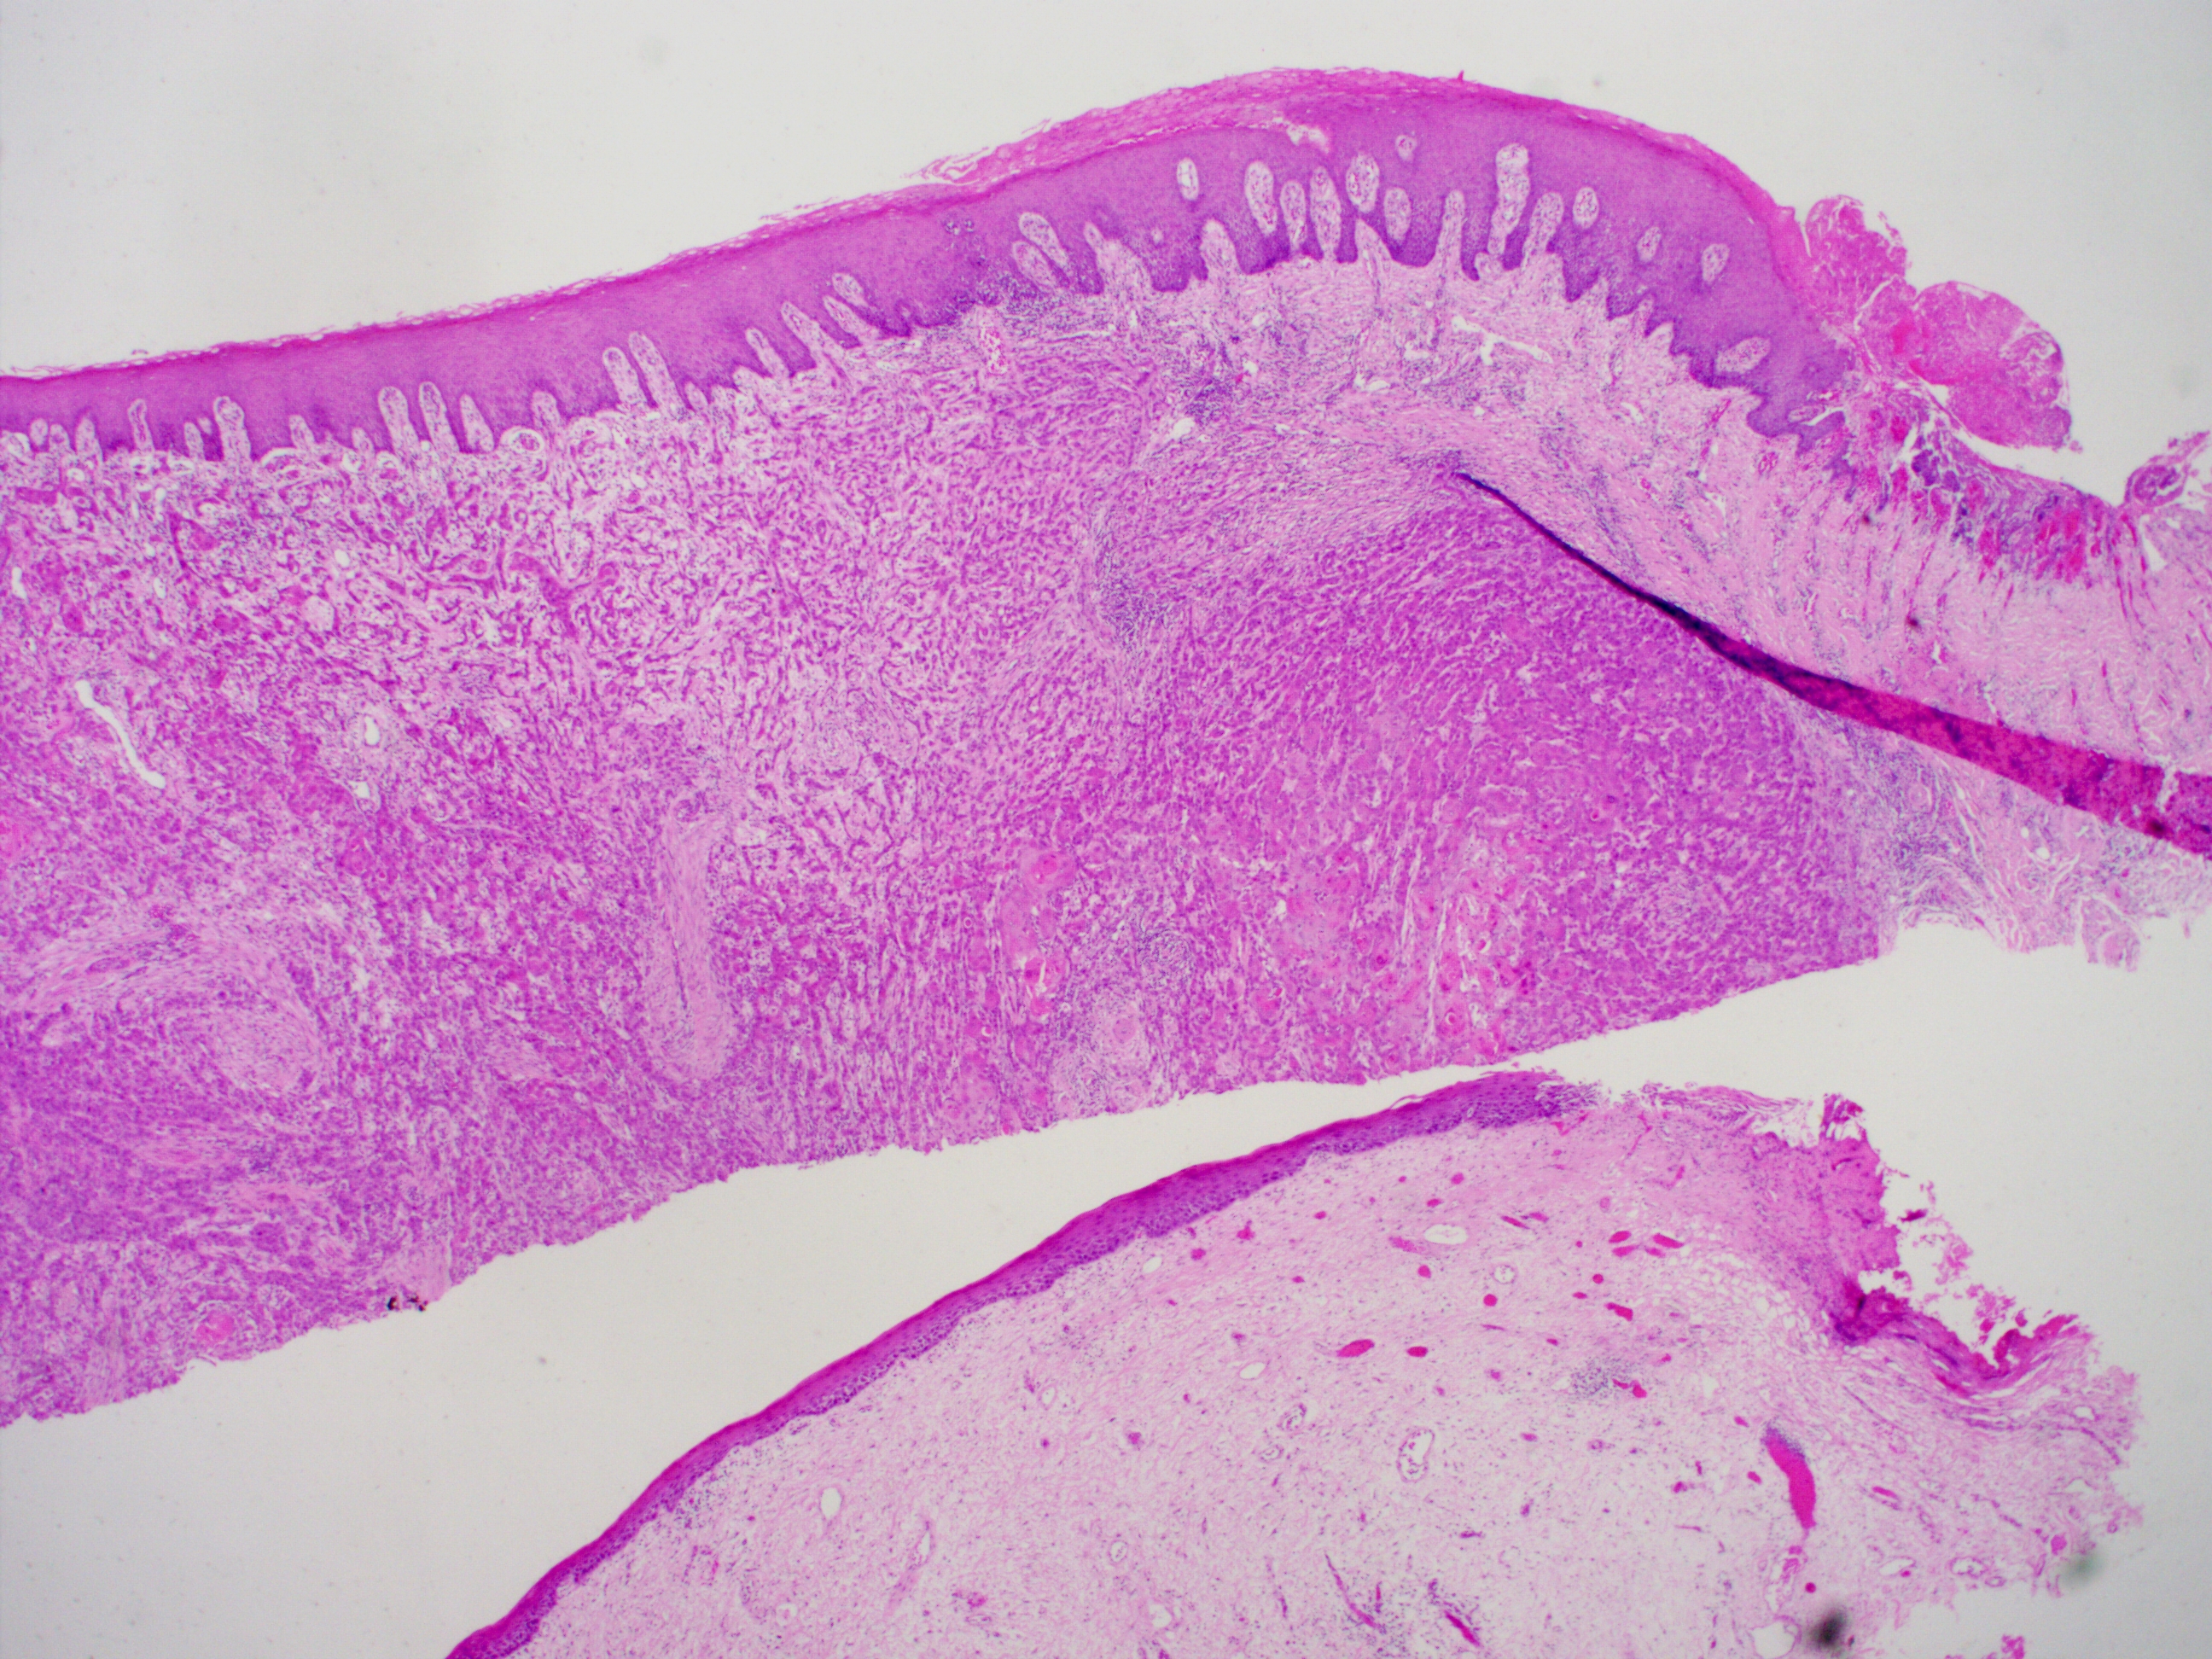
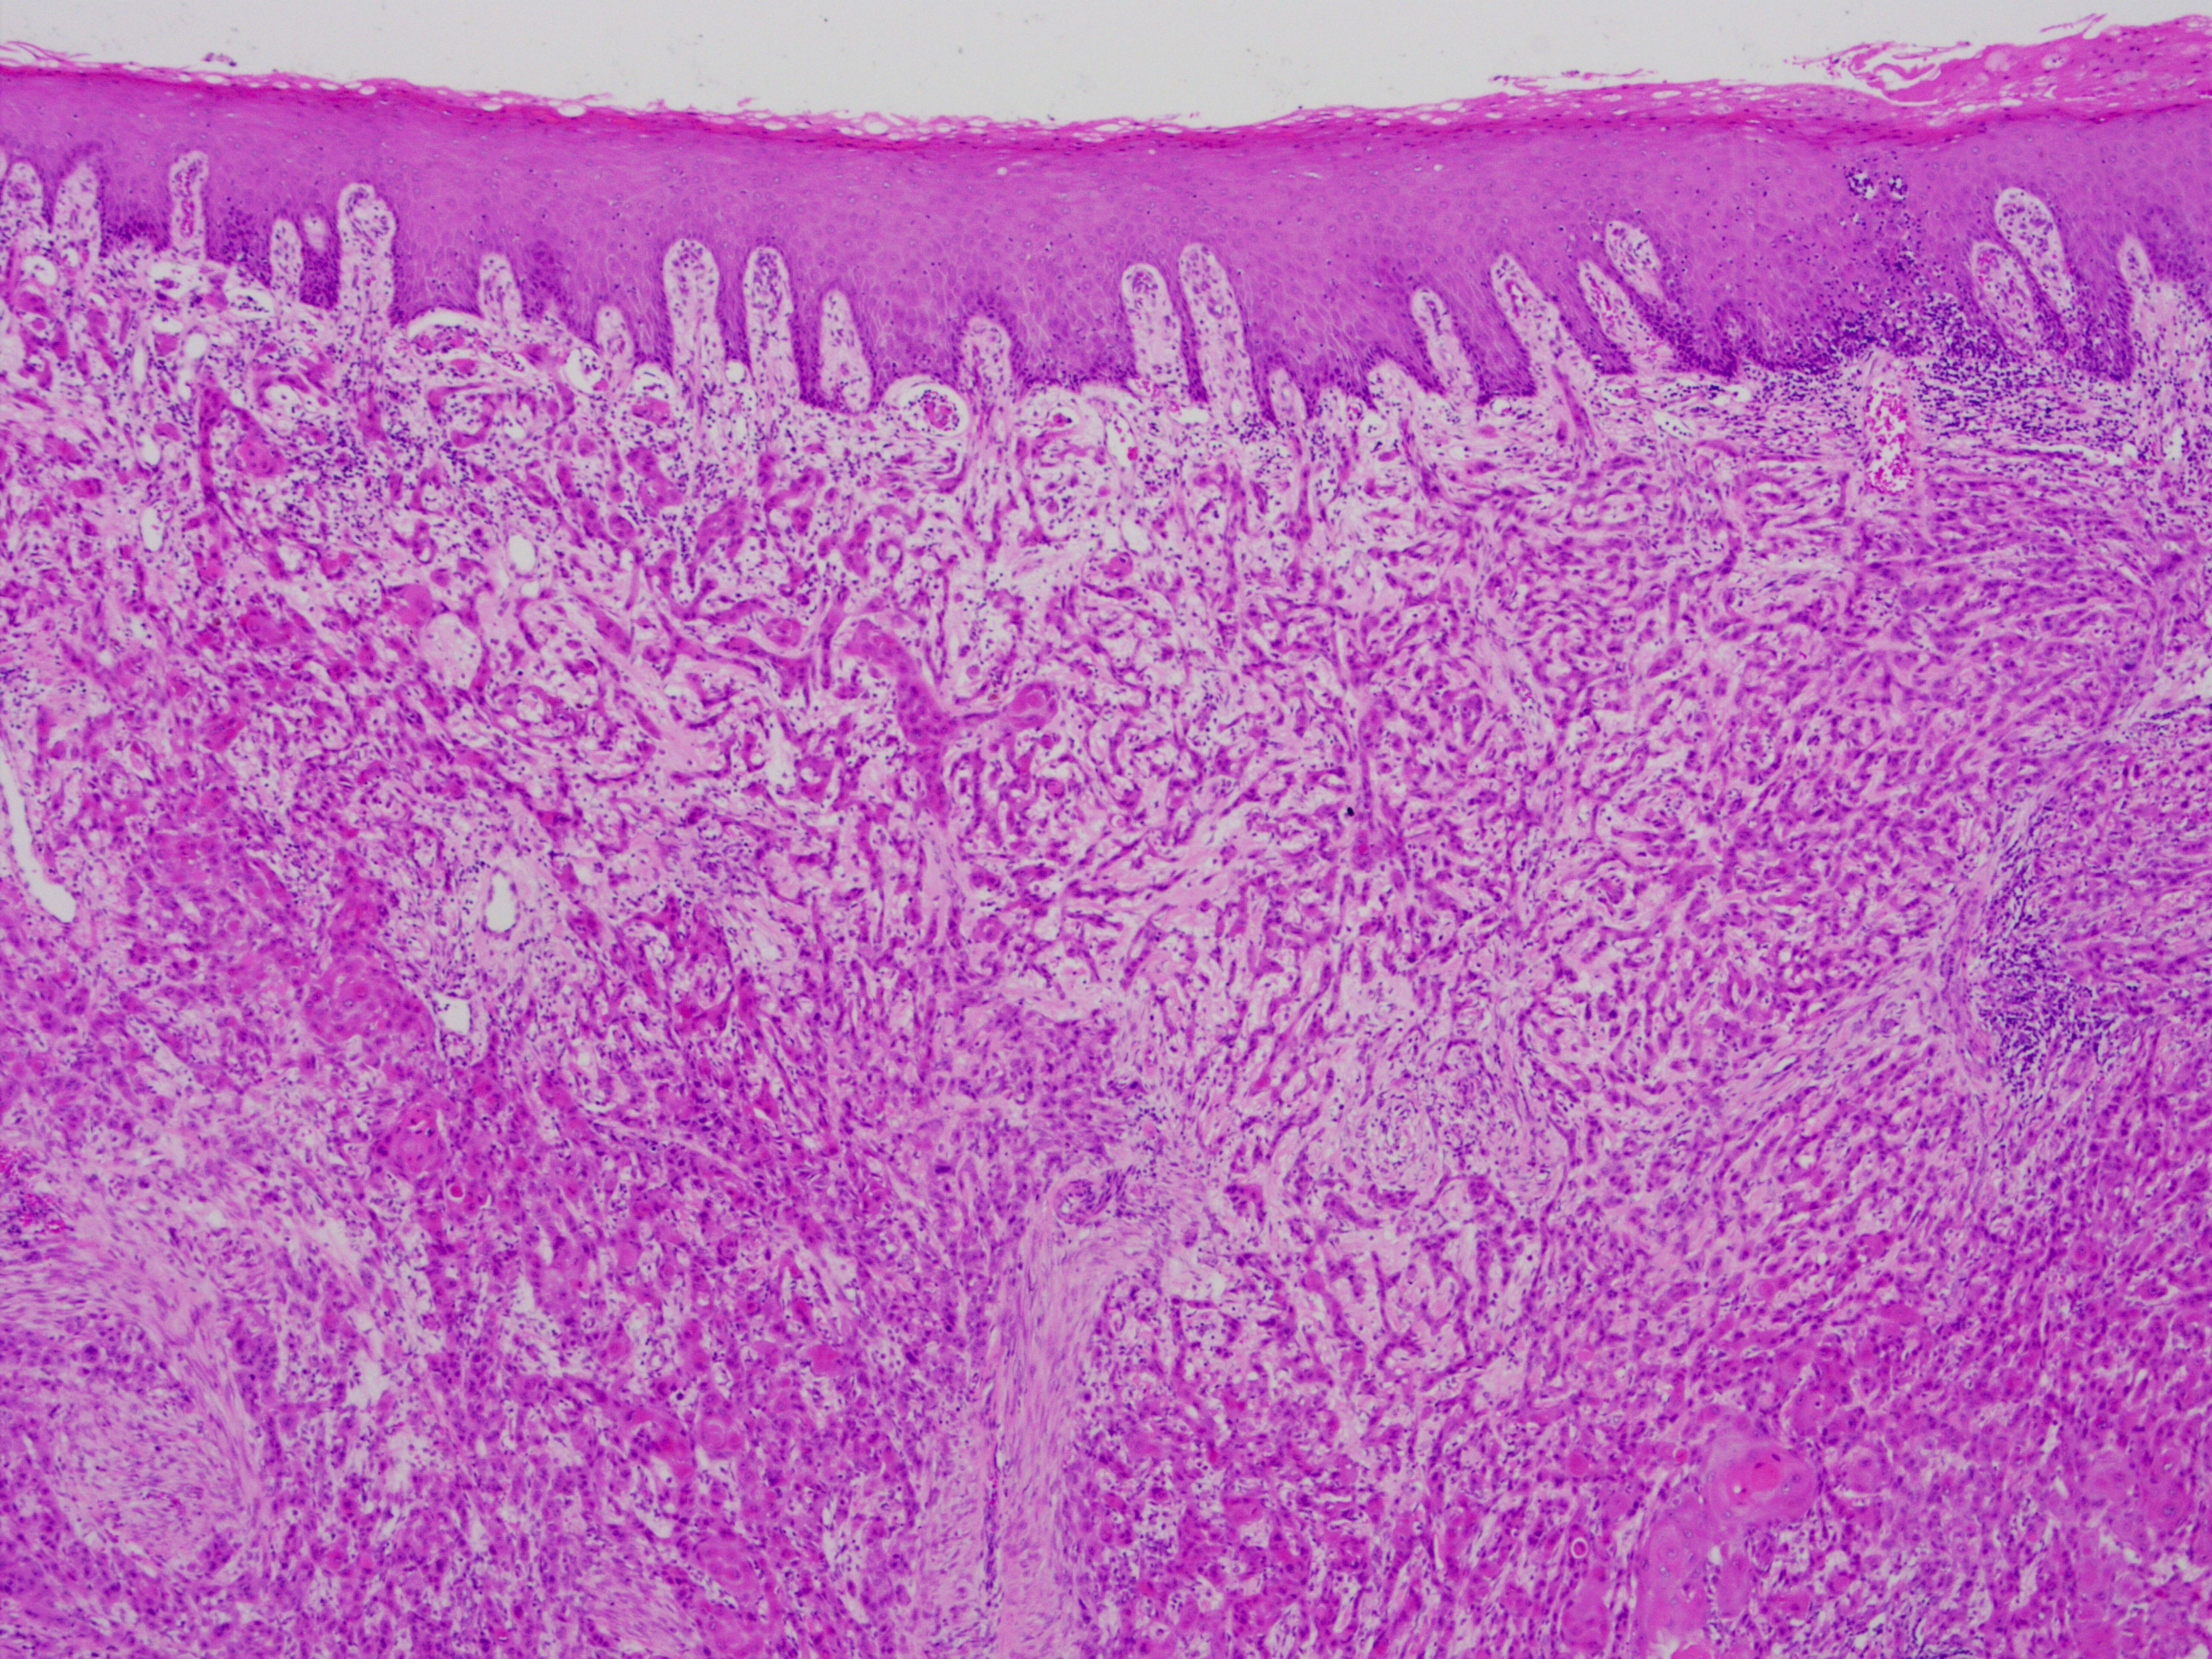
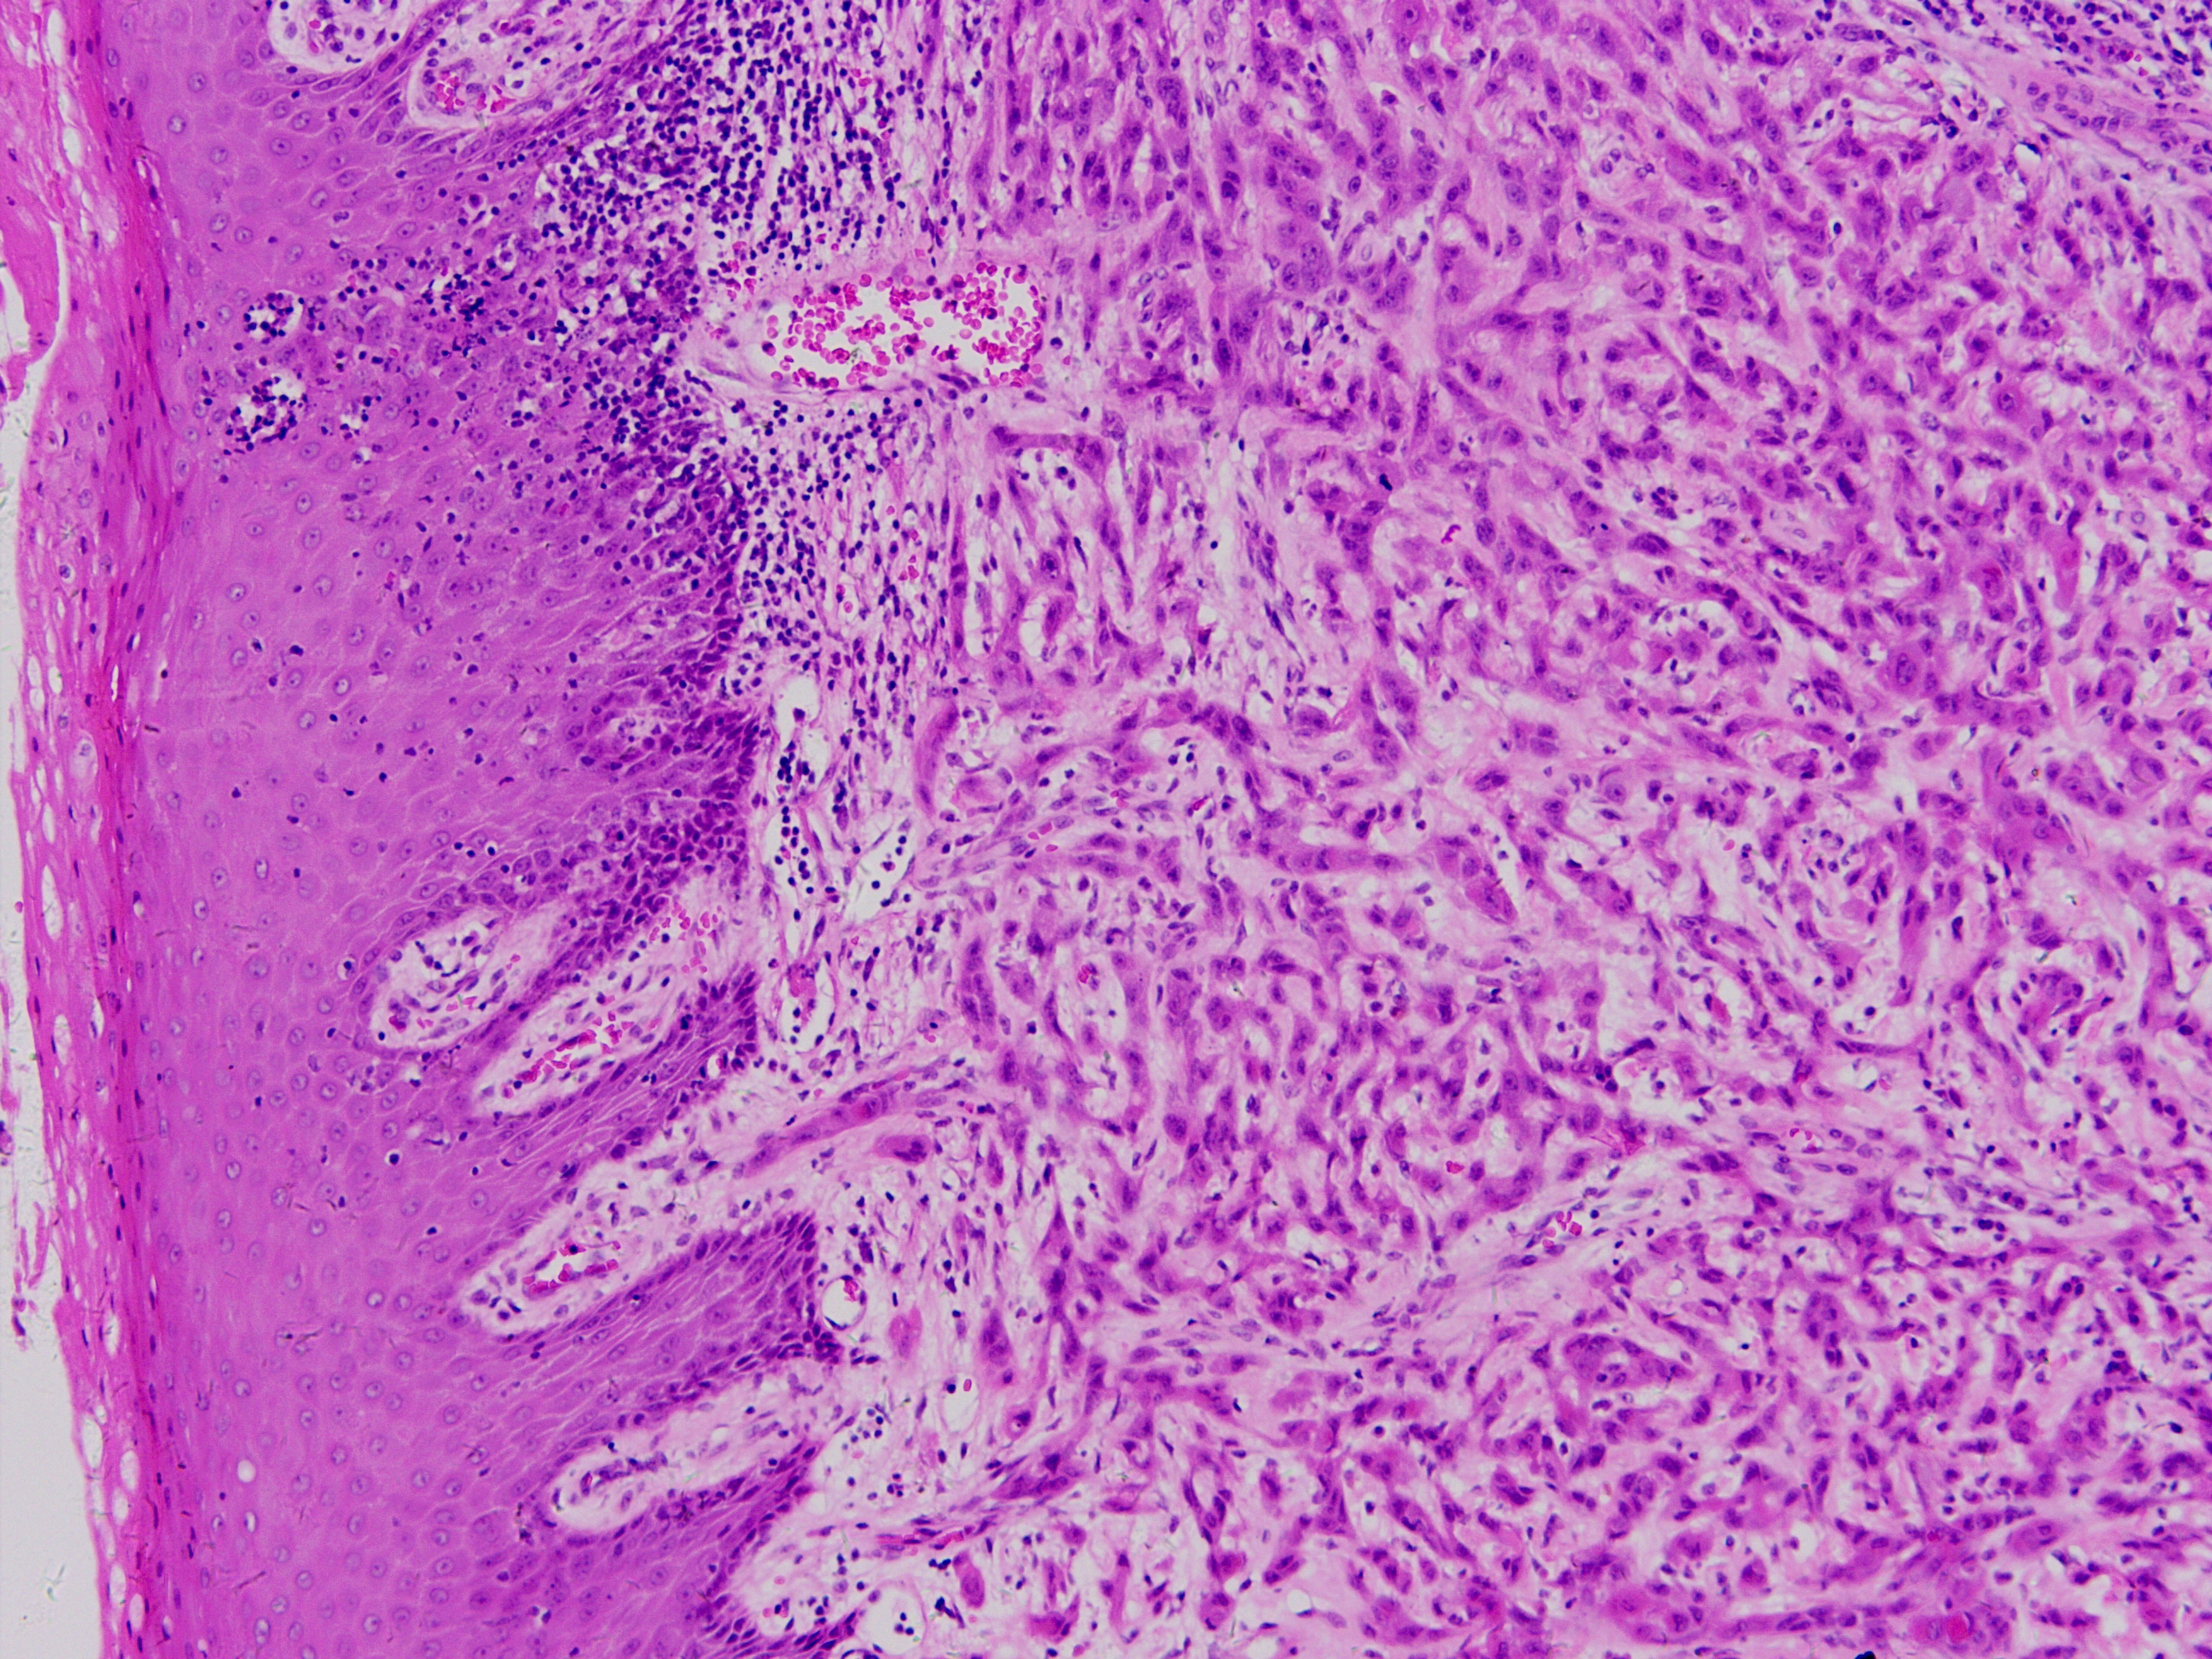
Three views of one area using 2x, 4x and 10x objectives, in that order: a lesion removed from the gingiva or jaw, stained with H&E, showing the lesion.
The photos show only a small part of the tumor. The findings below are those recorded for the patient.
Diagnosis: squamous cell carcinoma
Histologic grade: moderately differentiated
Vascular invasion: not recorded
Perineural invasion: not recorded
Metastasis to head and neck lymph nodes: recorded
Surgical margin: negative